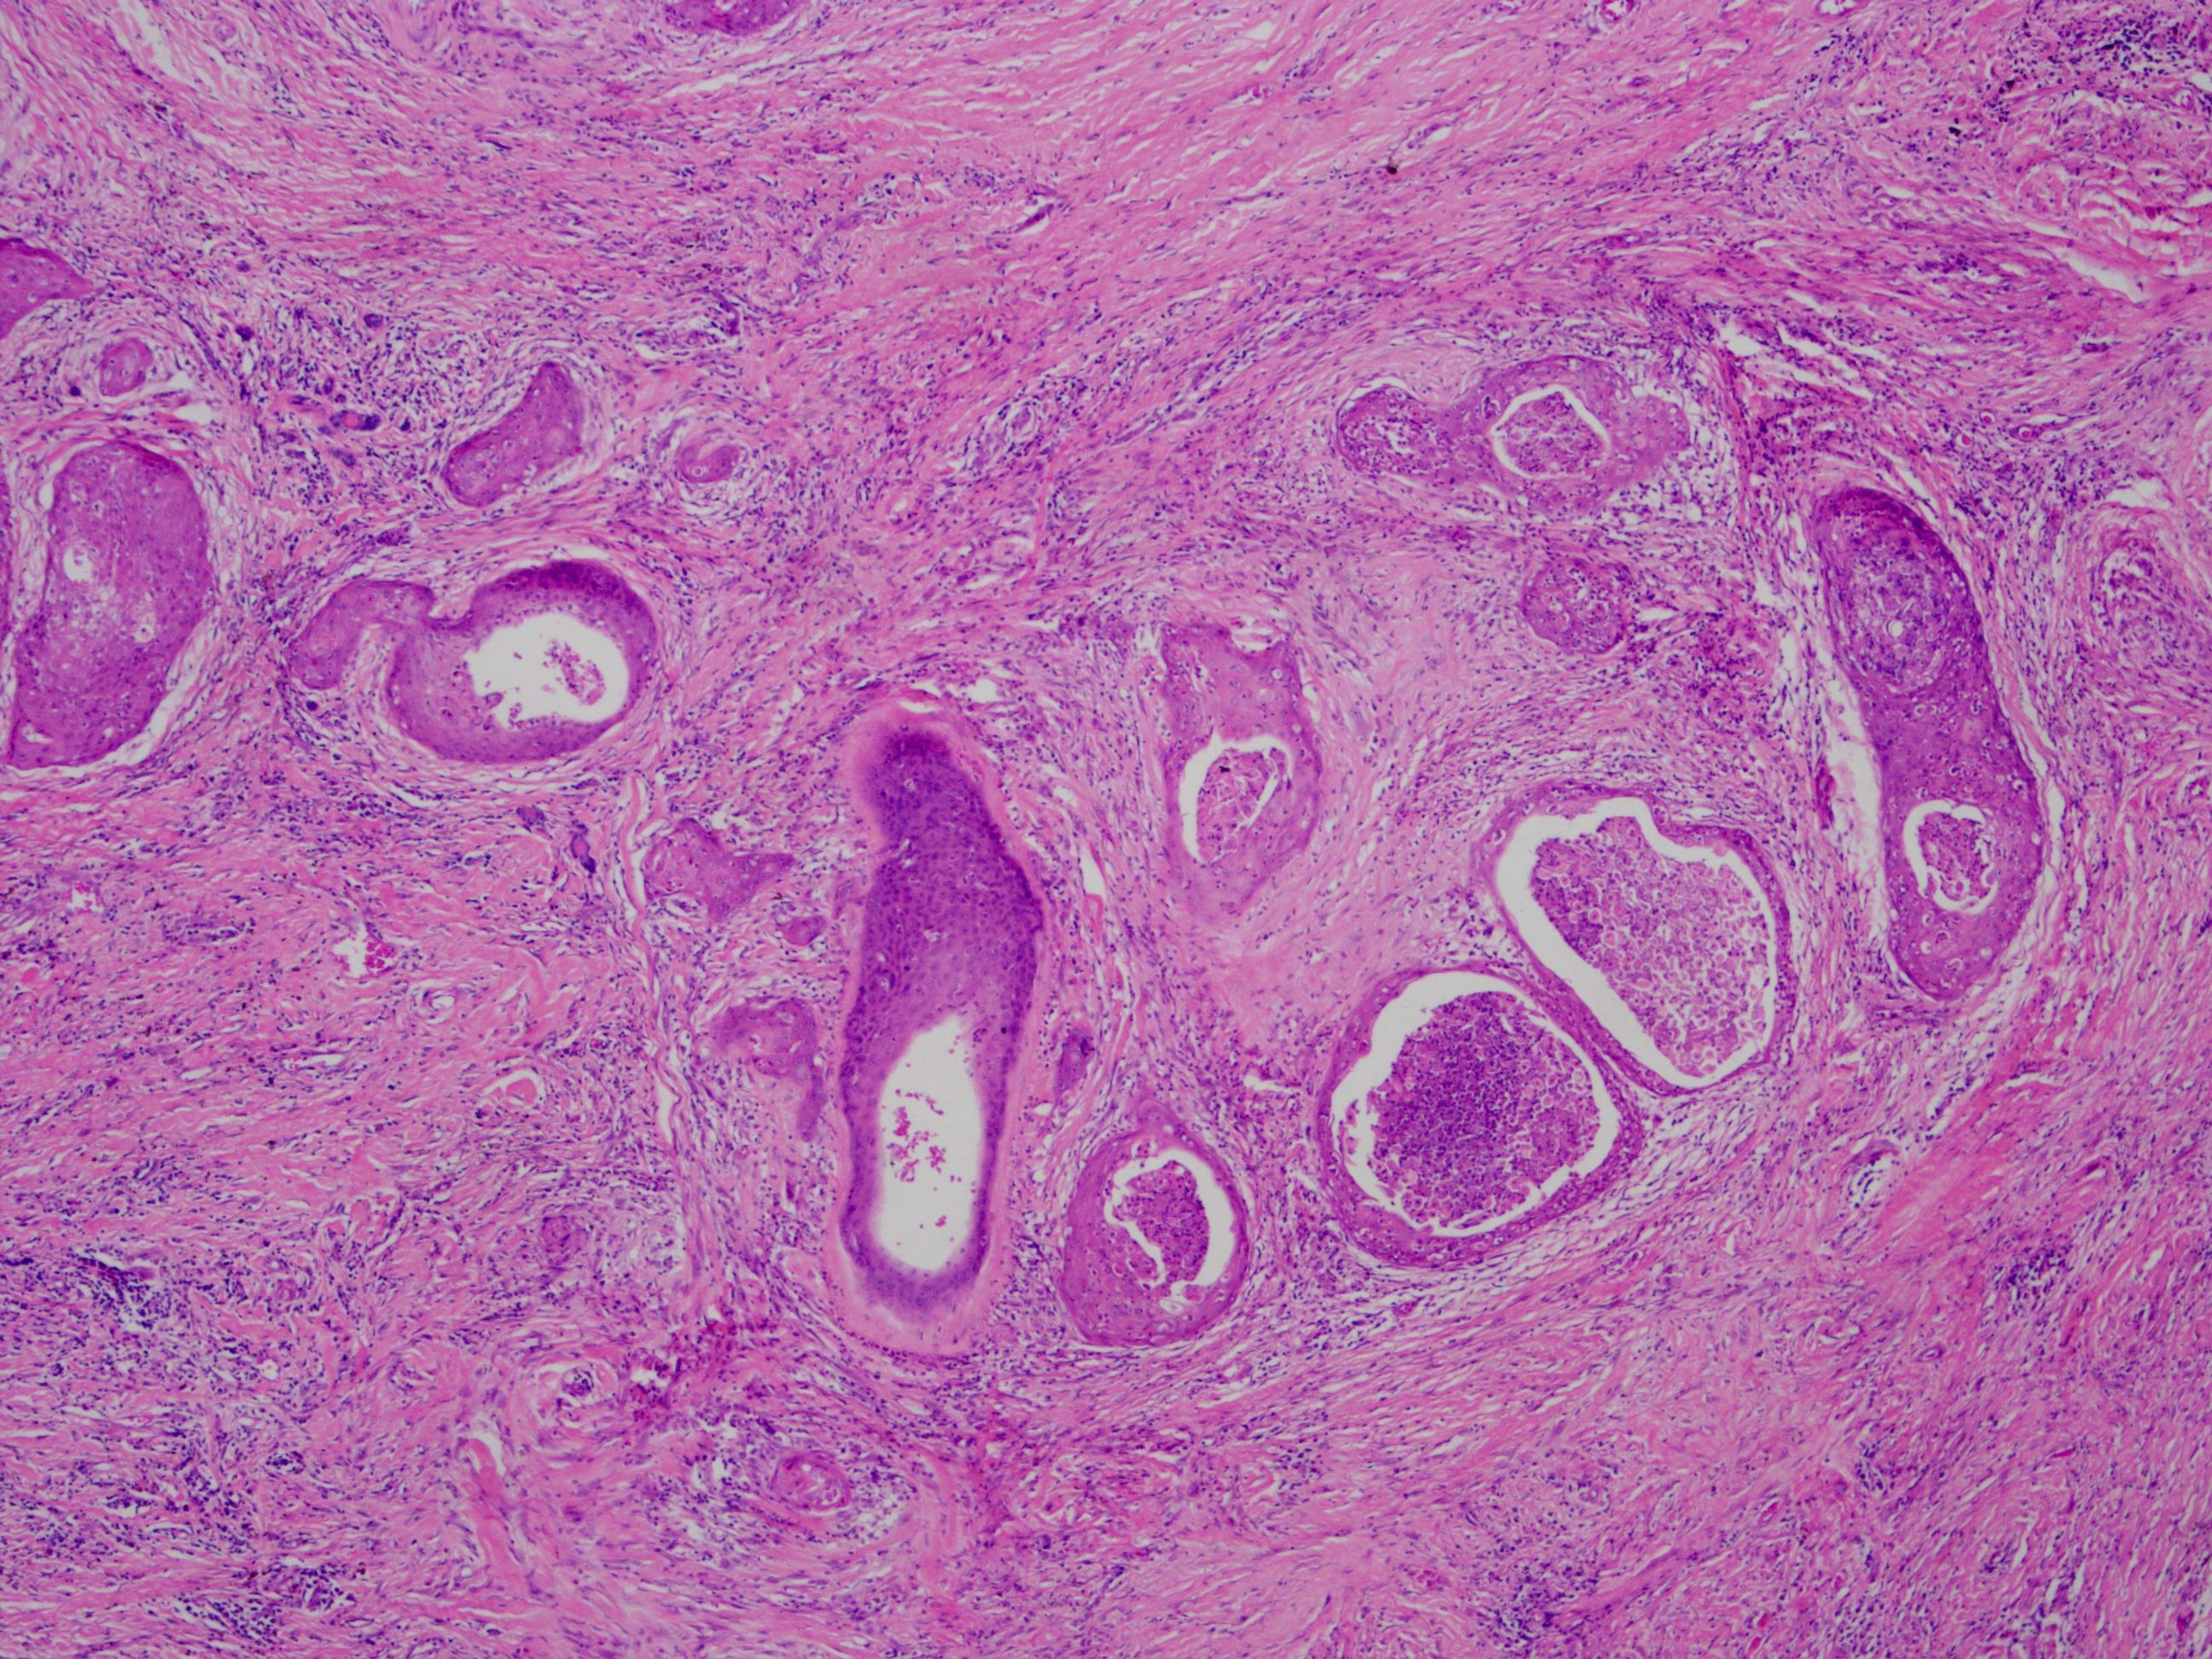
Image 1: H&E stain, total magnification 40×.
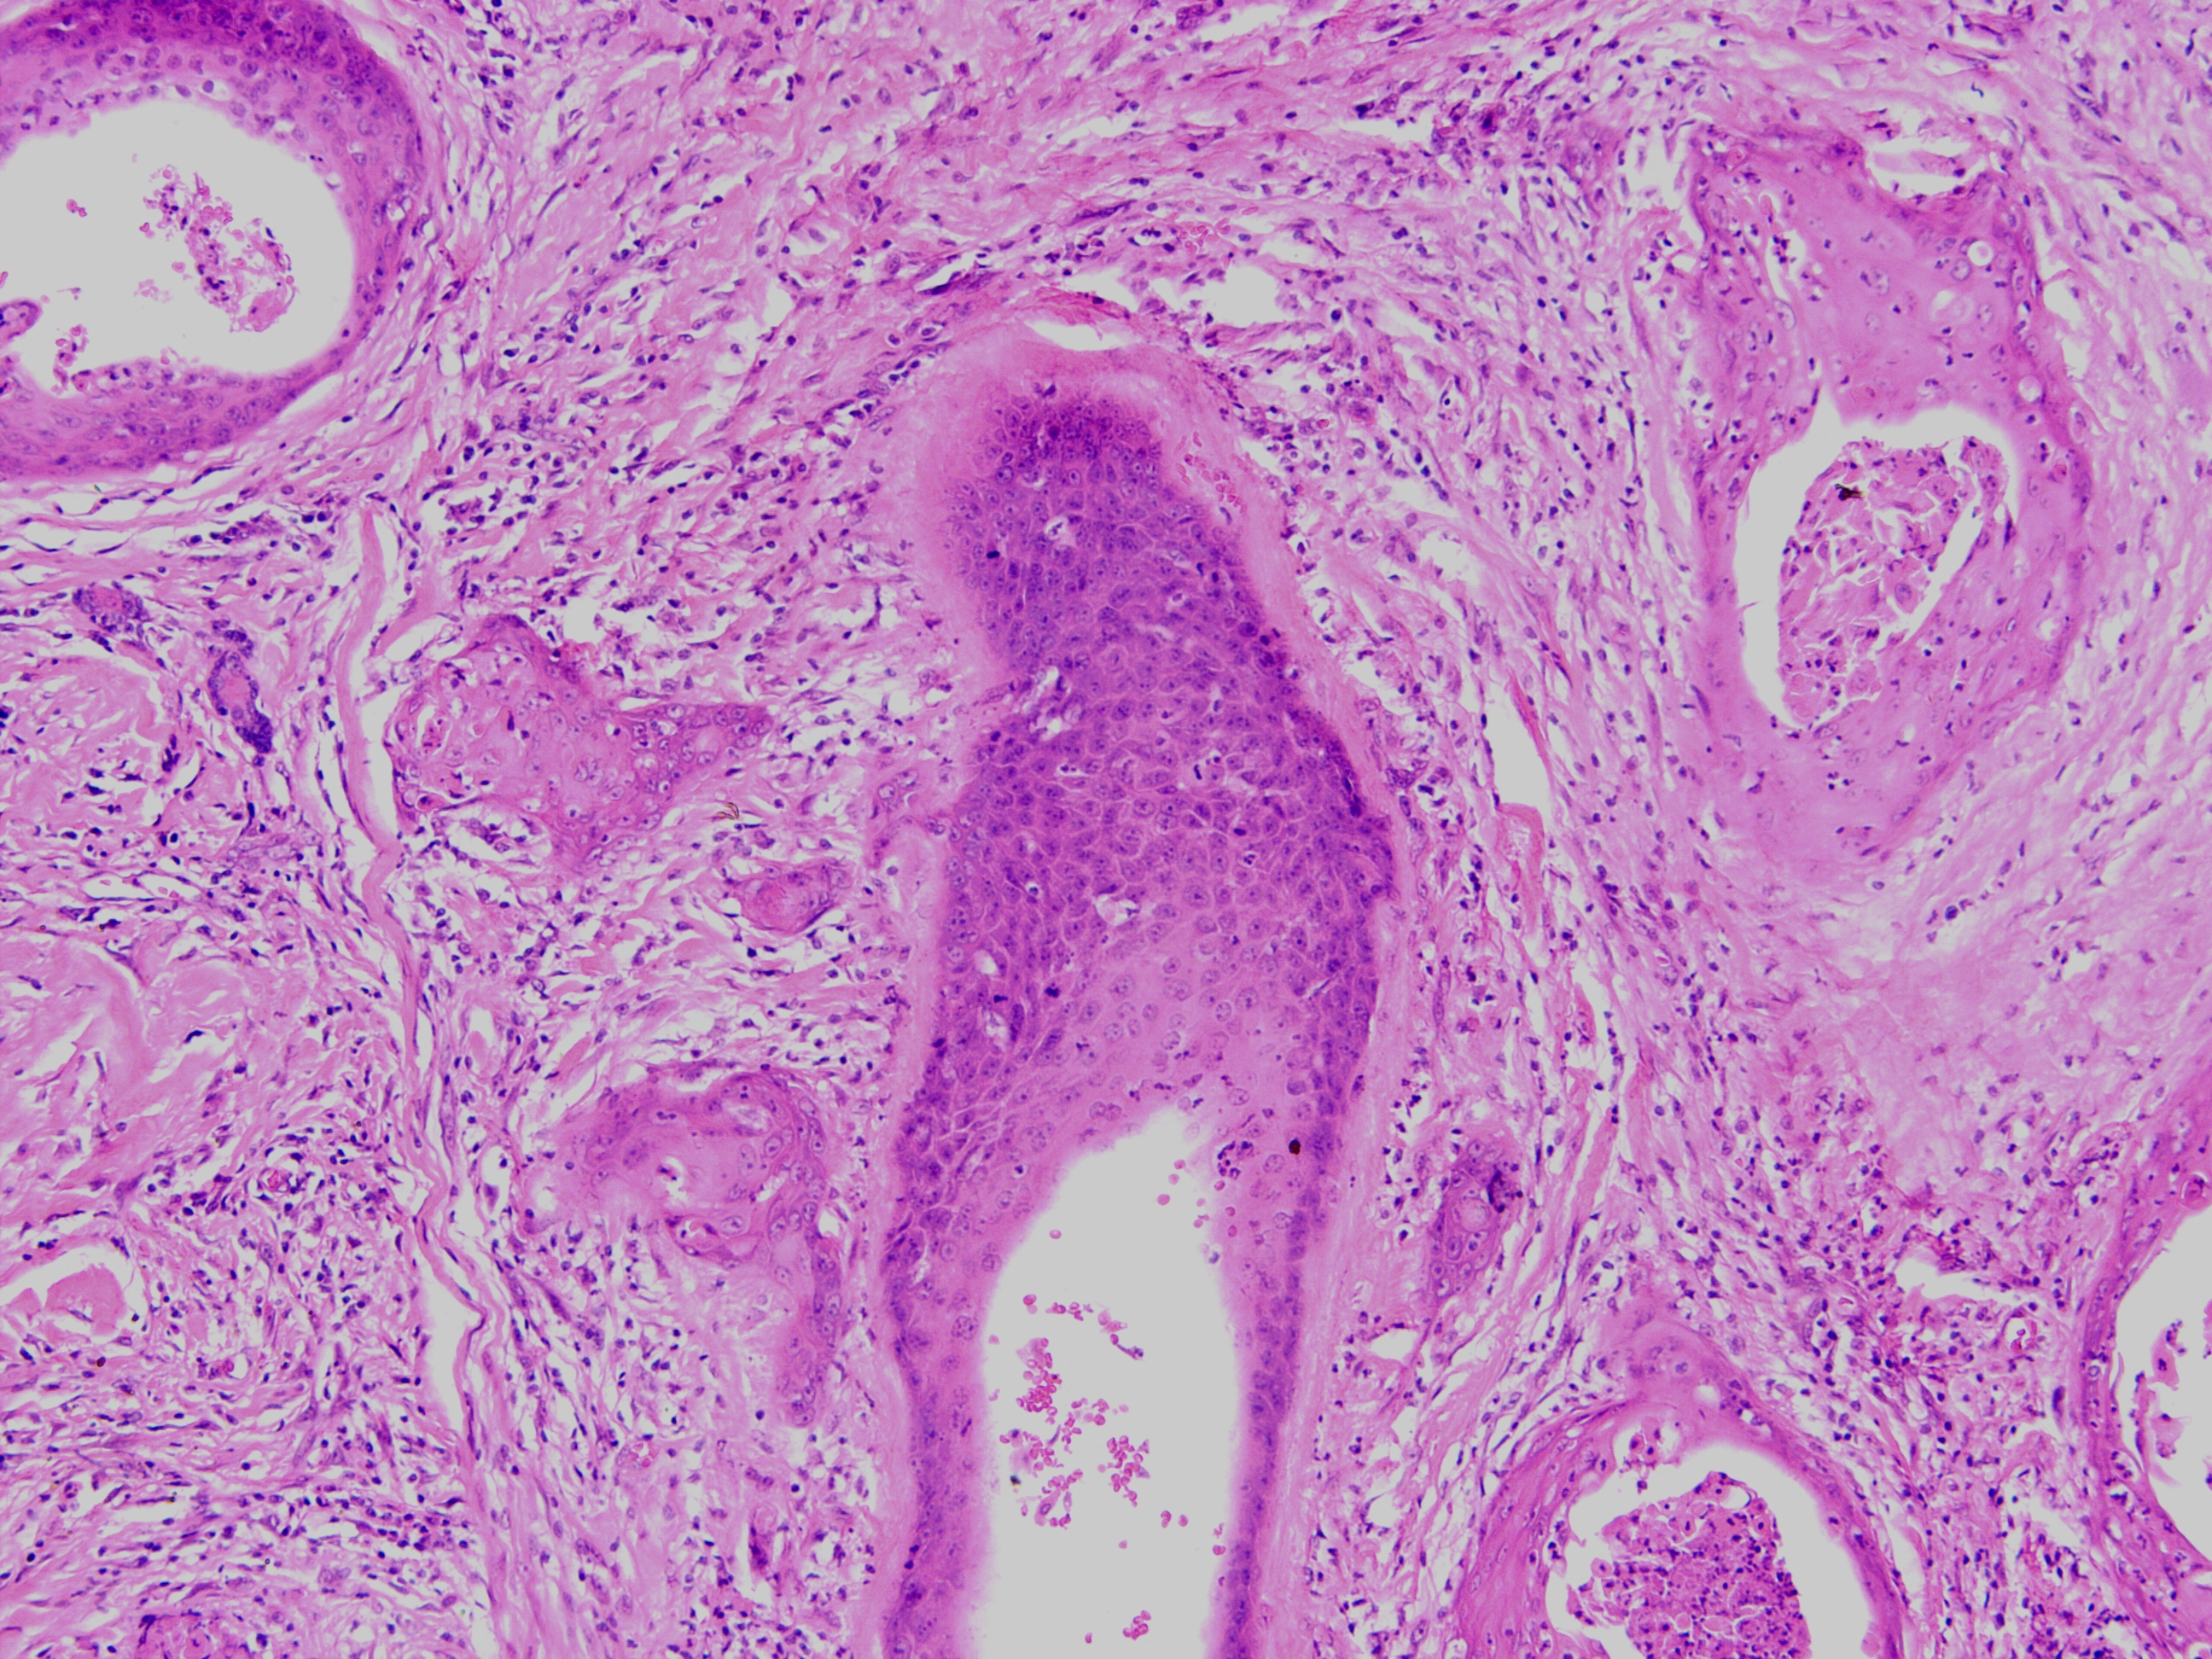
Image 2: H&E stain, total magnification 100×.
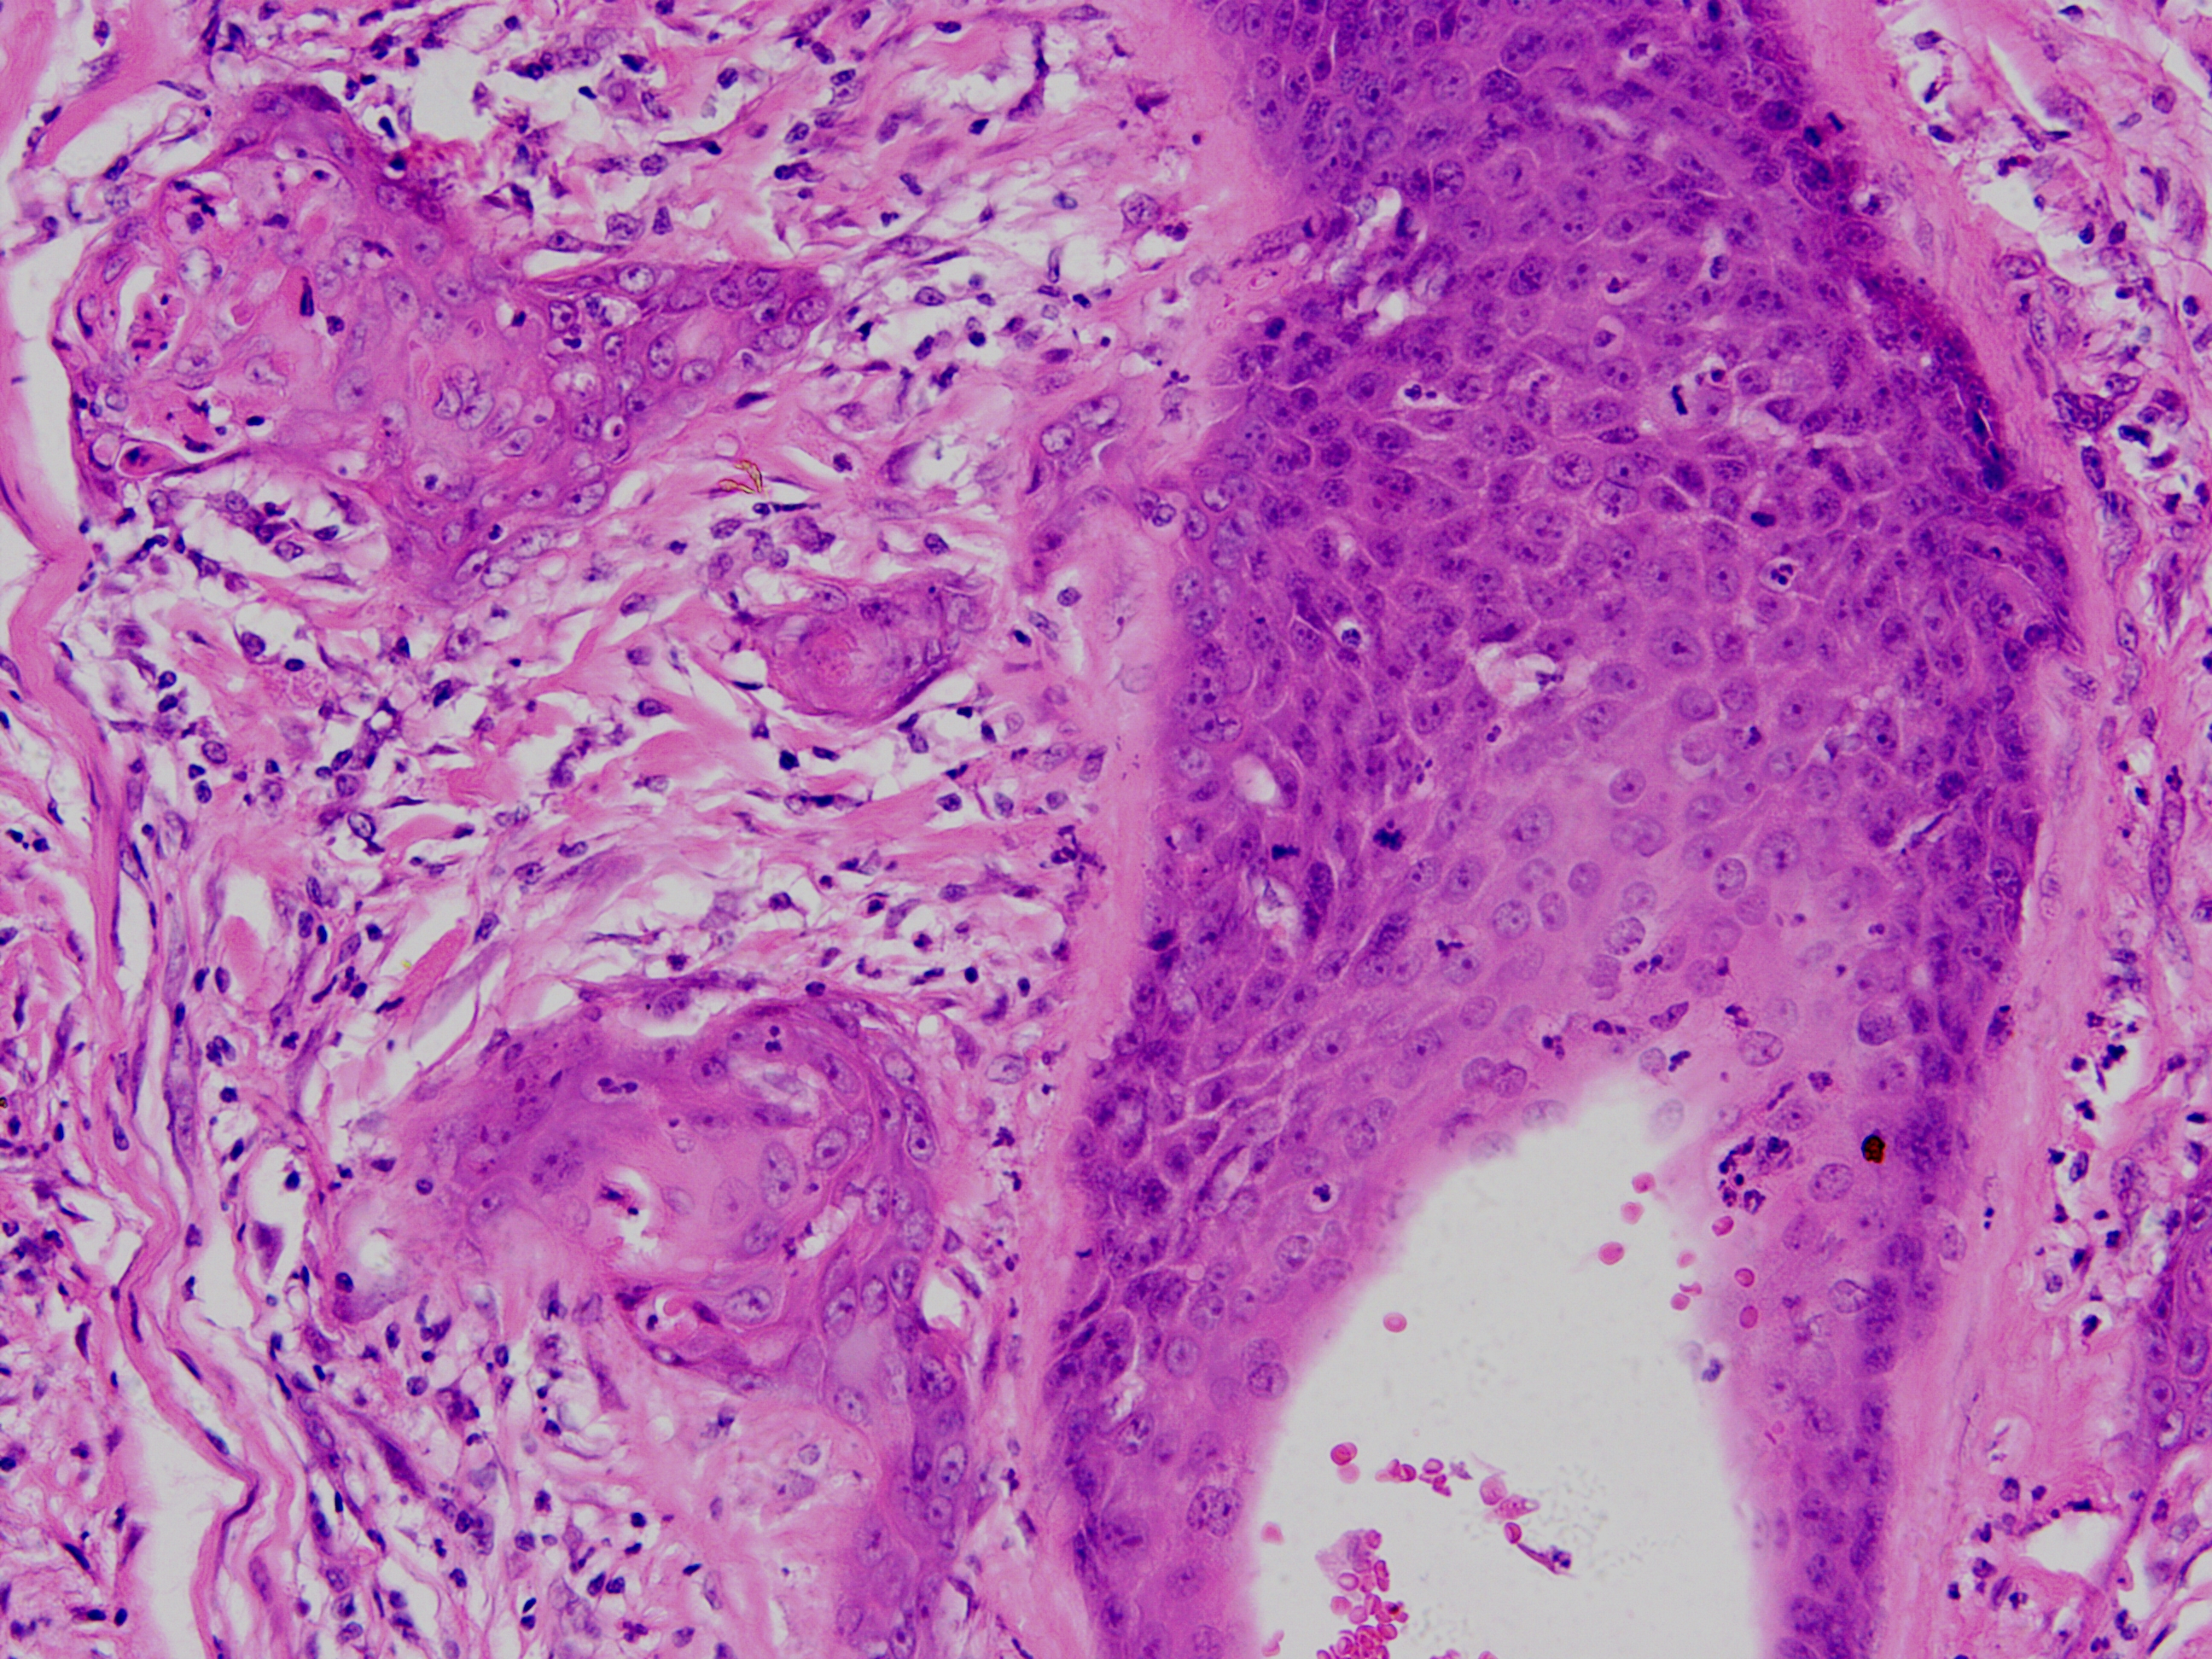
Image 3: H&E stain, total magnification 200×.
Formalin-fixed, paraffin-embedded tissue from the gingiva or jaw, stained with H&E; three microscope photos from the tumor core.
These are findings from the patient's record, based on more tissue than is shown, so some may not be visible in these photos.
Diagnosis: oral squamous cell carcinoma
Histologic grade: moderately differentiated
Perineural invasion (PNI): not noted
Vascular invasion: not noted
Lymph node metastasis: not noted
Surgical margin: negative